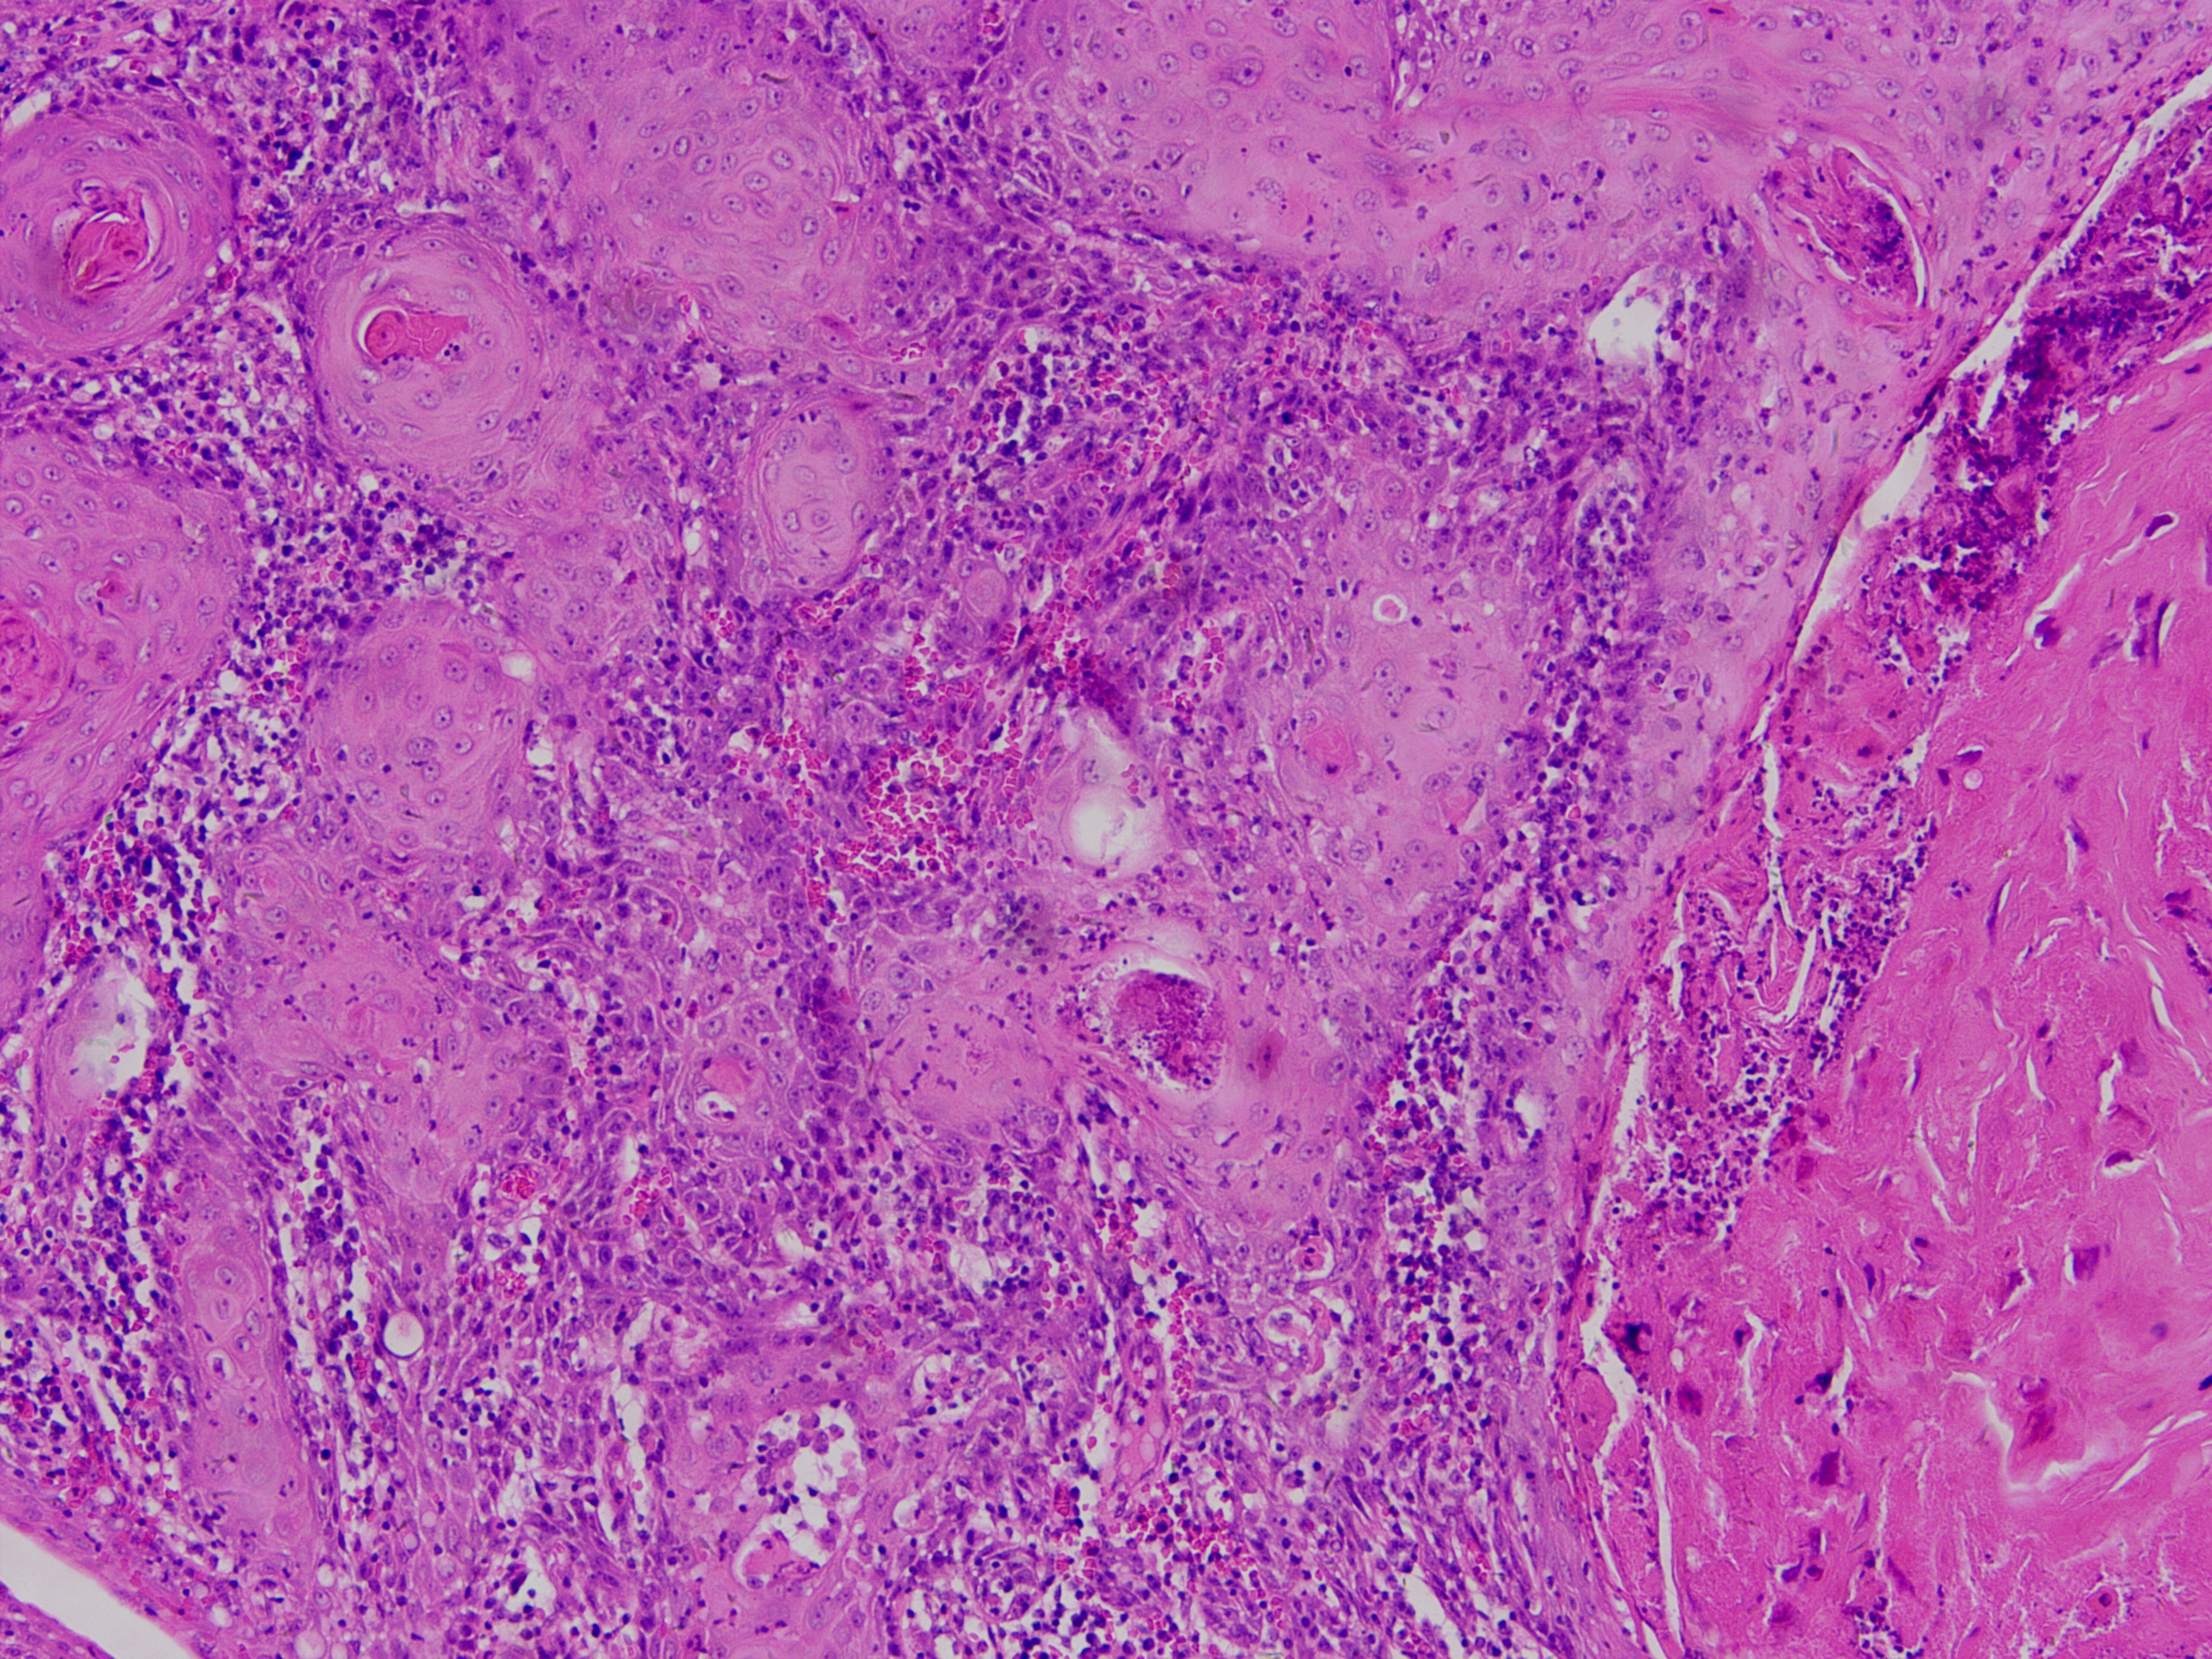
Above: total magnification 100×.
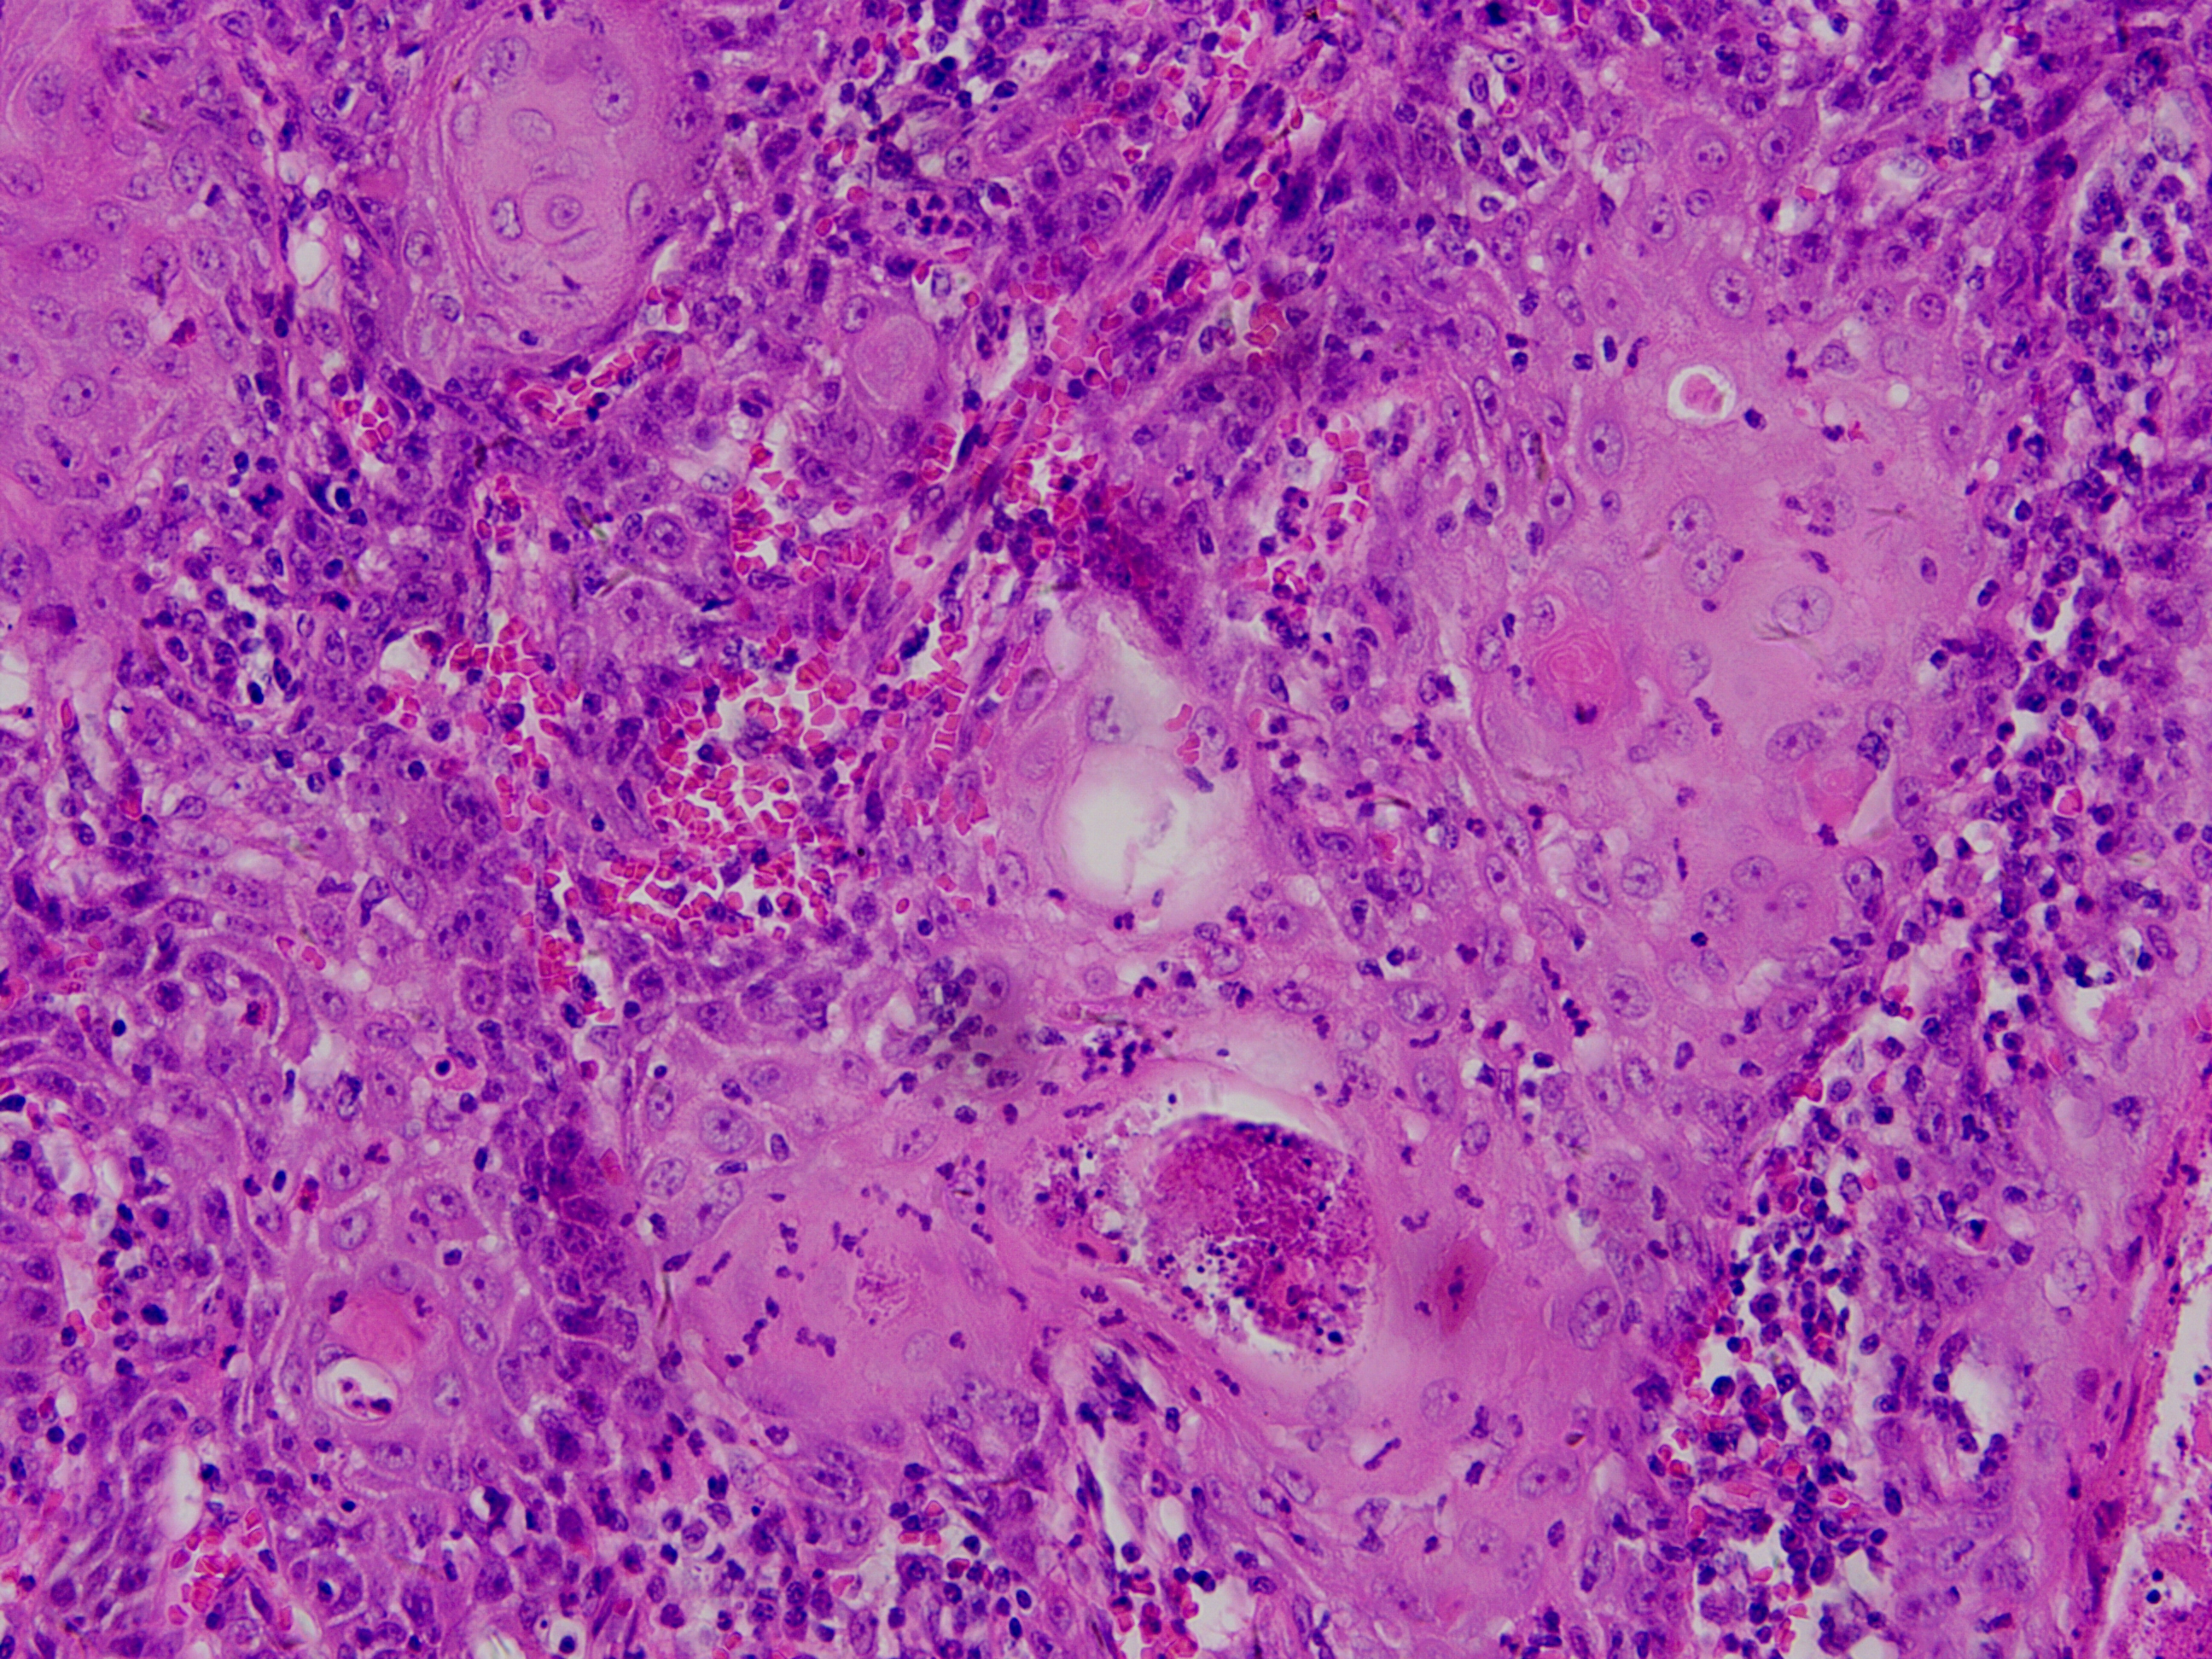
Above: total magnification 200×.
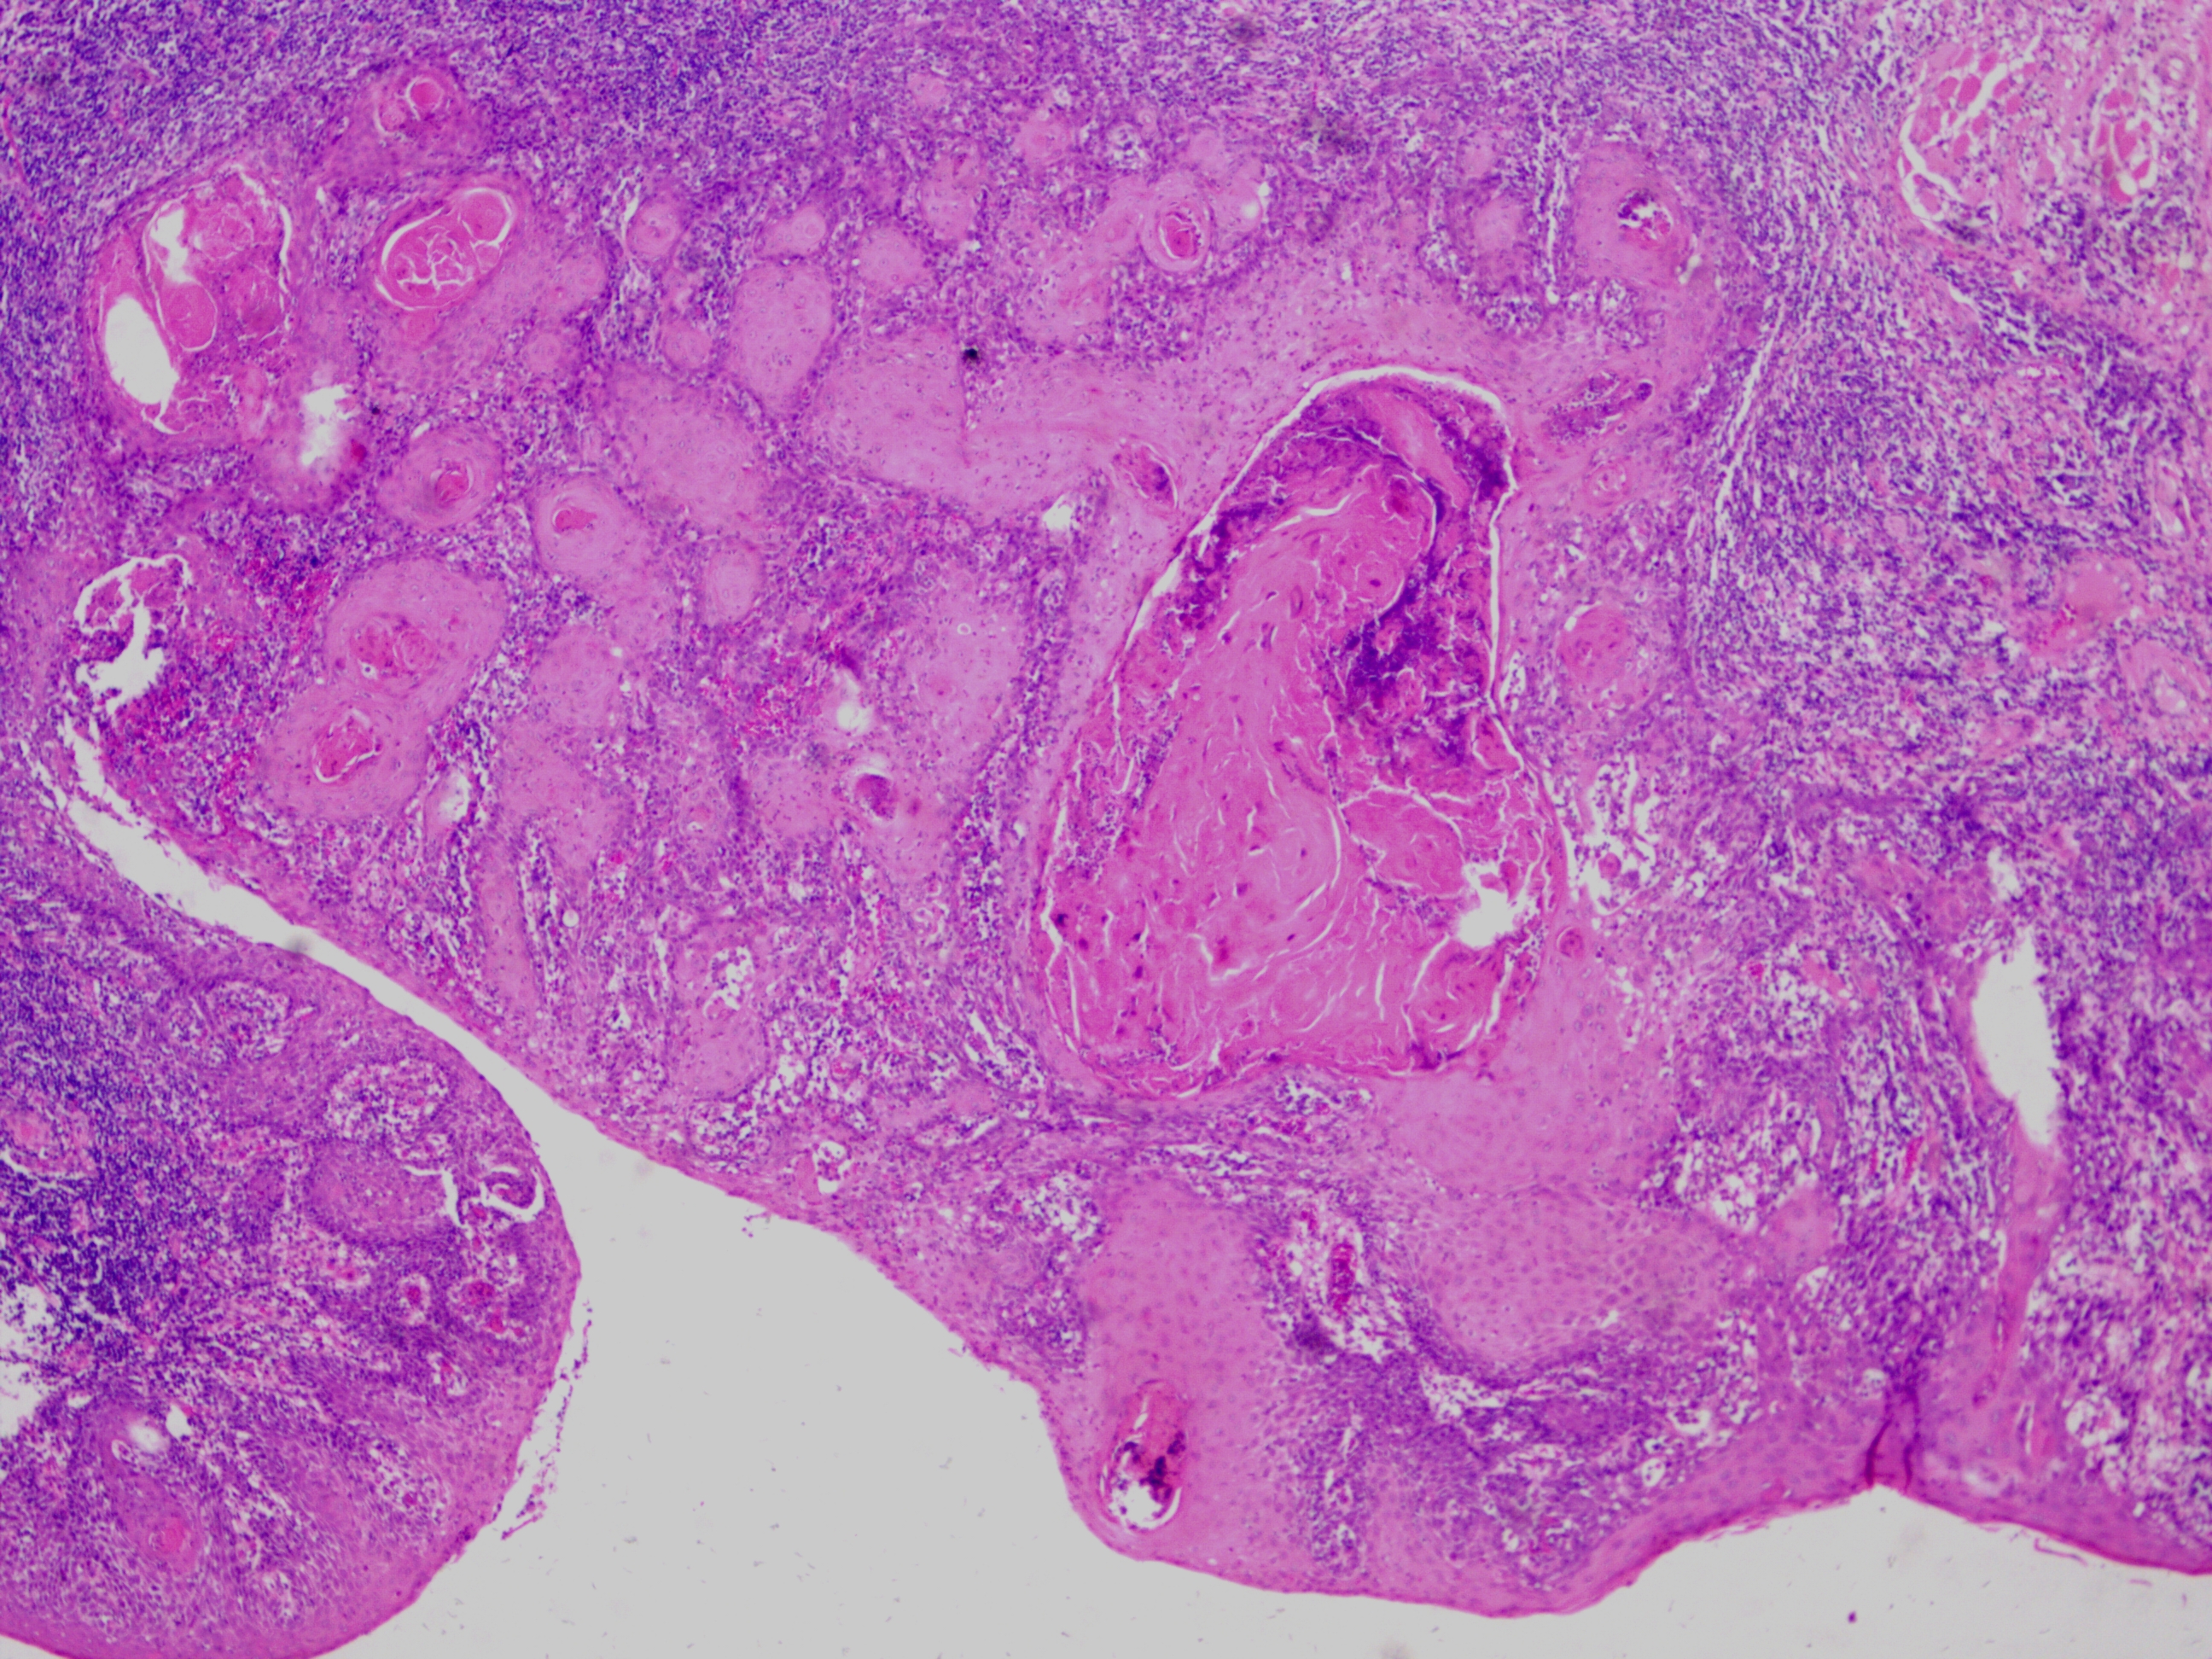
Above: total magnification 40×.
Light microscopy, hematoxylin and eosin stain, tissue from the tongue. In view is the center of the lesion.
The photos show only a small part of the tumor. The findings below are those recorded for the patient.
Diagnosis: squamous cell carcinoma
Tumor differentiation: moderately differentiated
Intravascular tumor emboli: not recorded
Perineural invasion (PNI): not recorded
Regional lymph node metastasis: not recorded
Surgical margin: clear of tumor